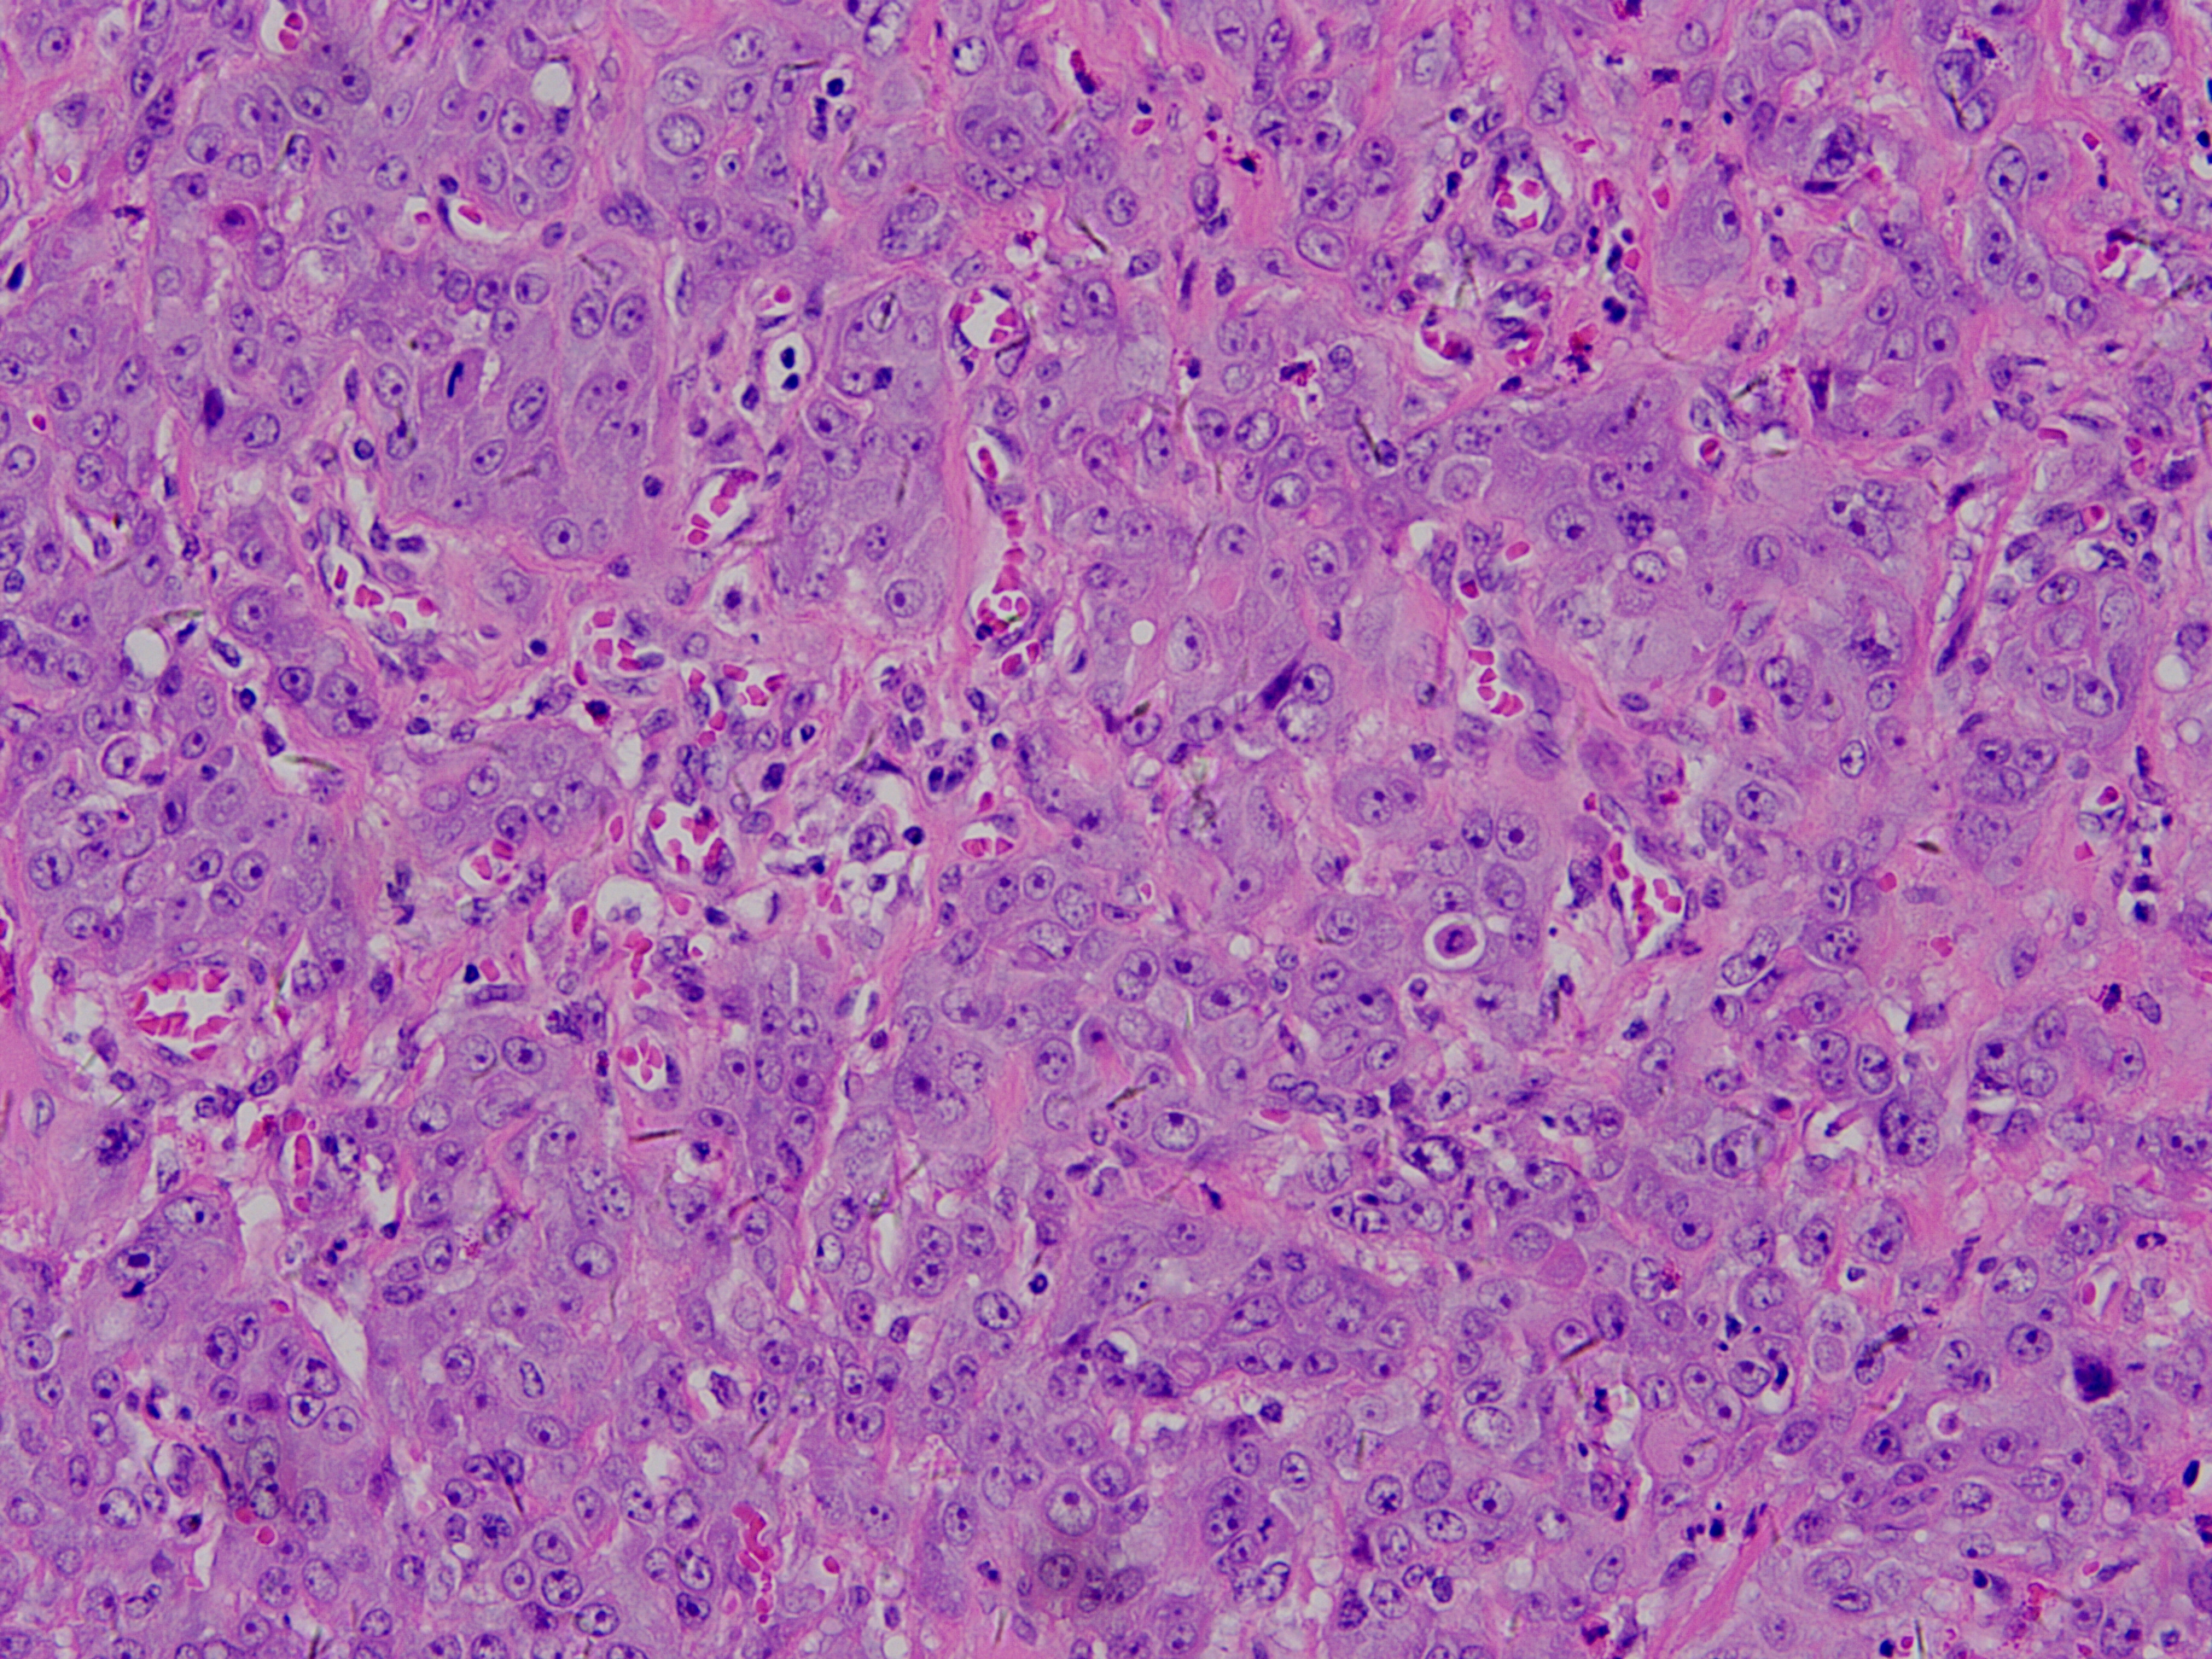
Image 1: H&E stain, ×200.
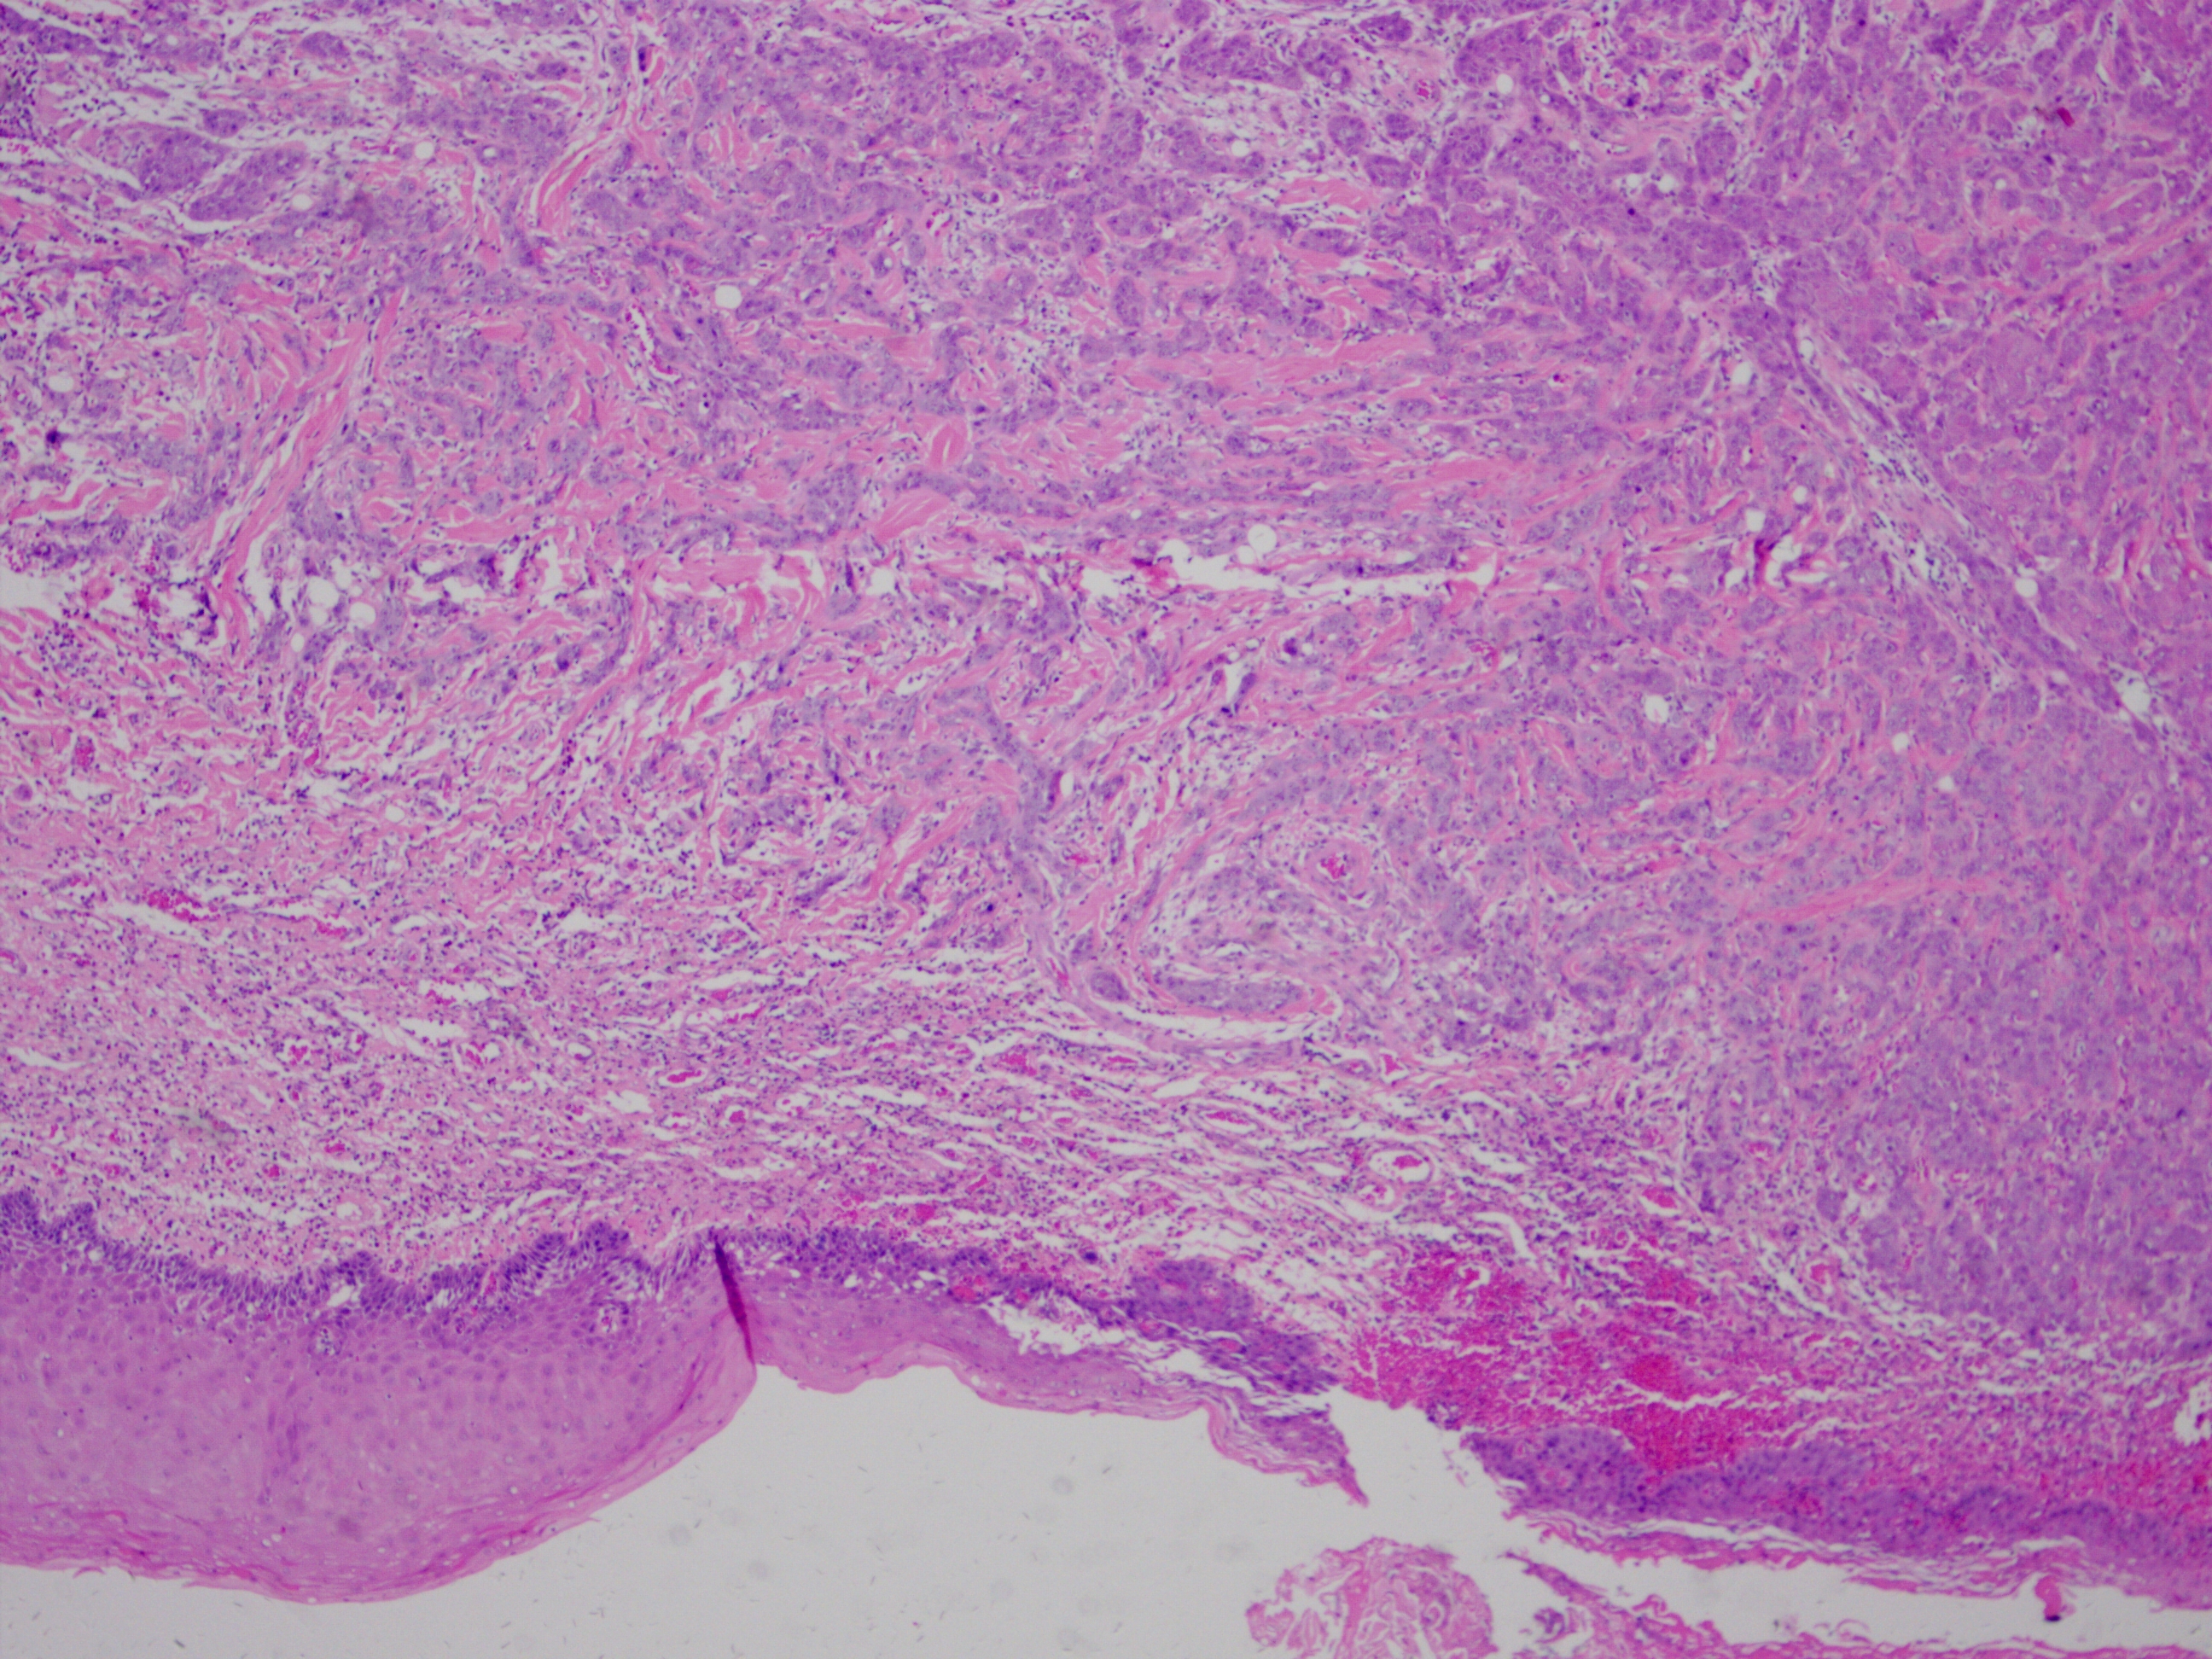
Image 2: H&E stain, ×40.
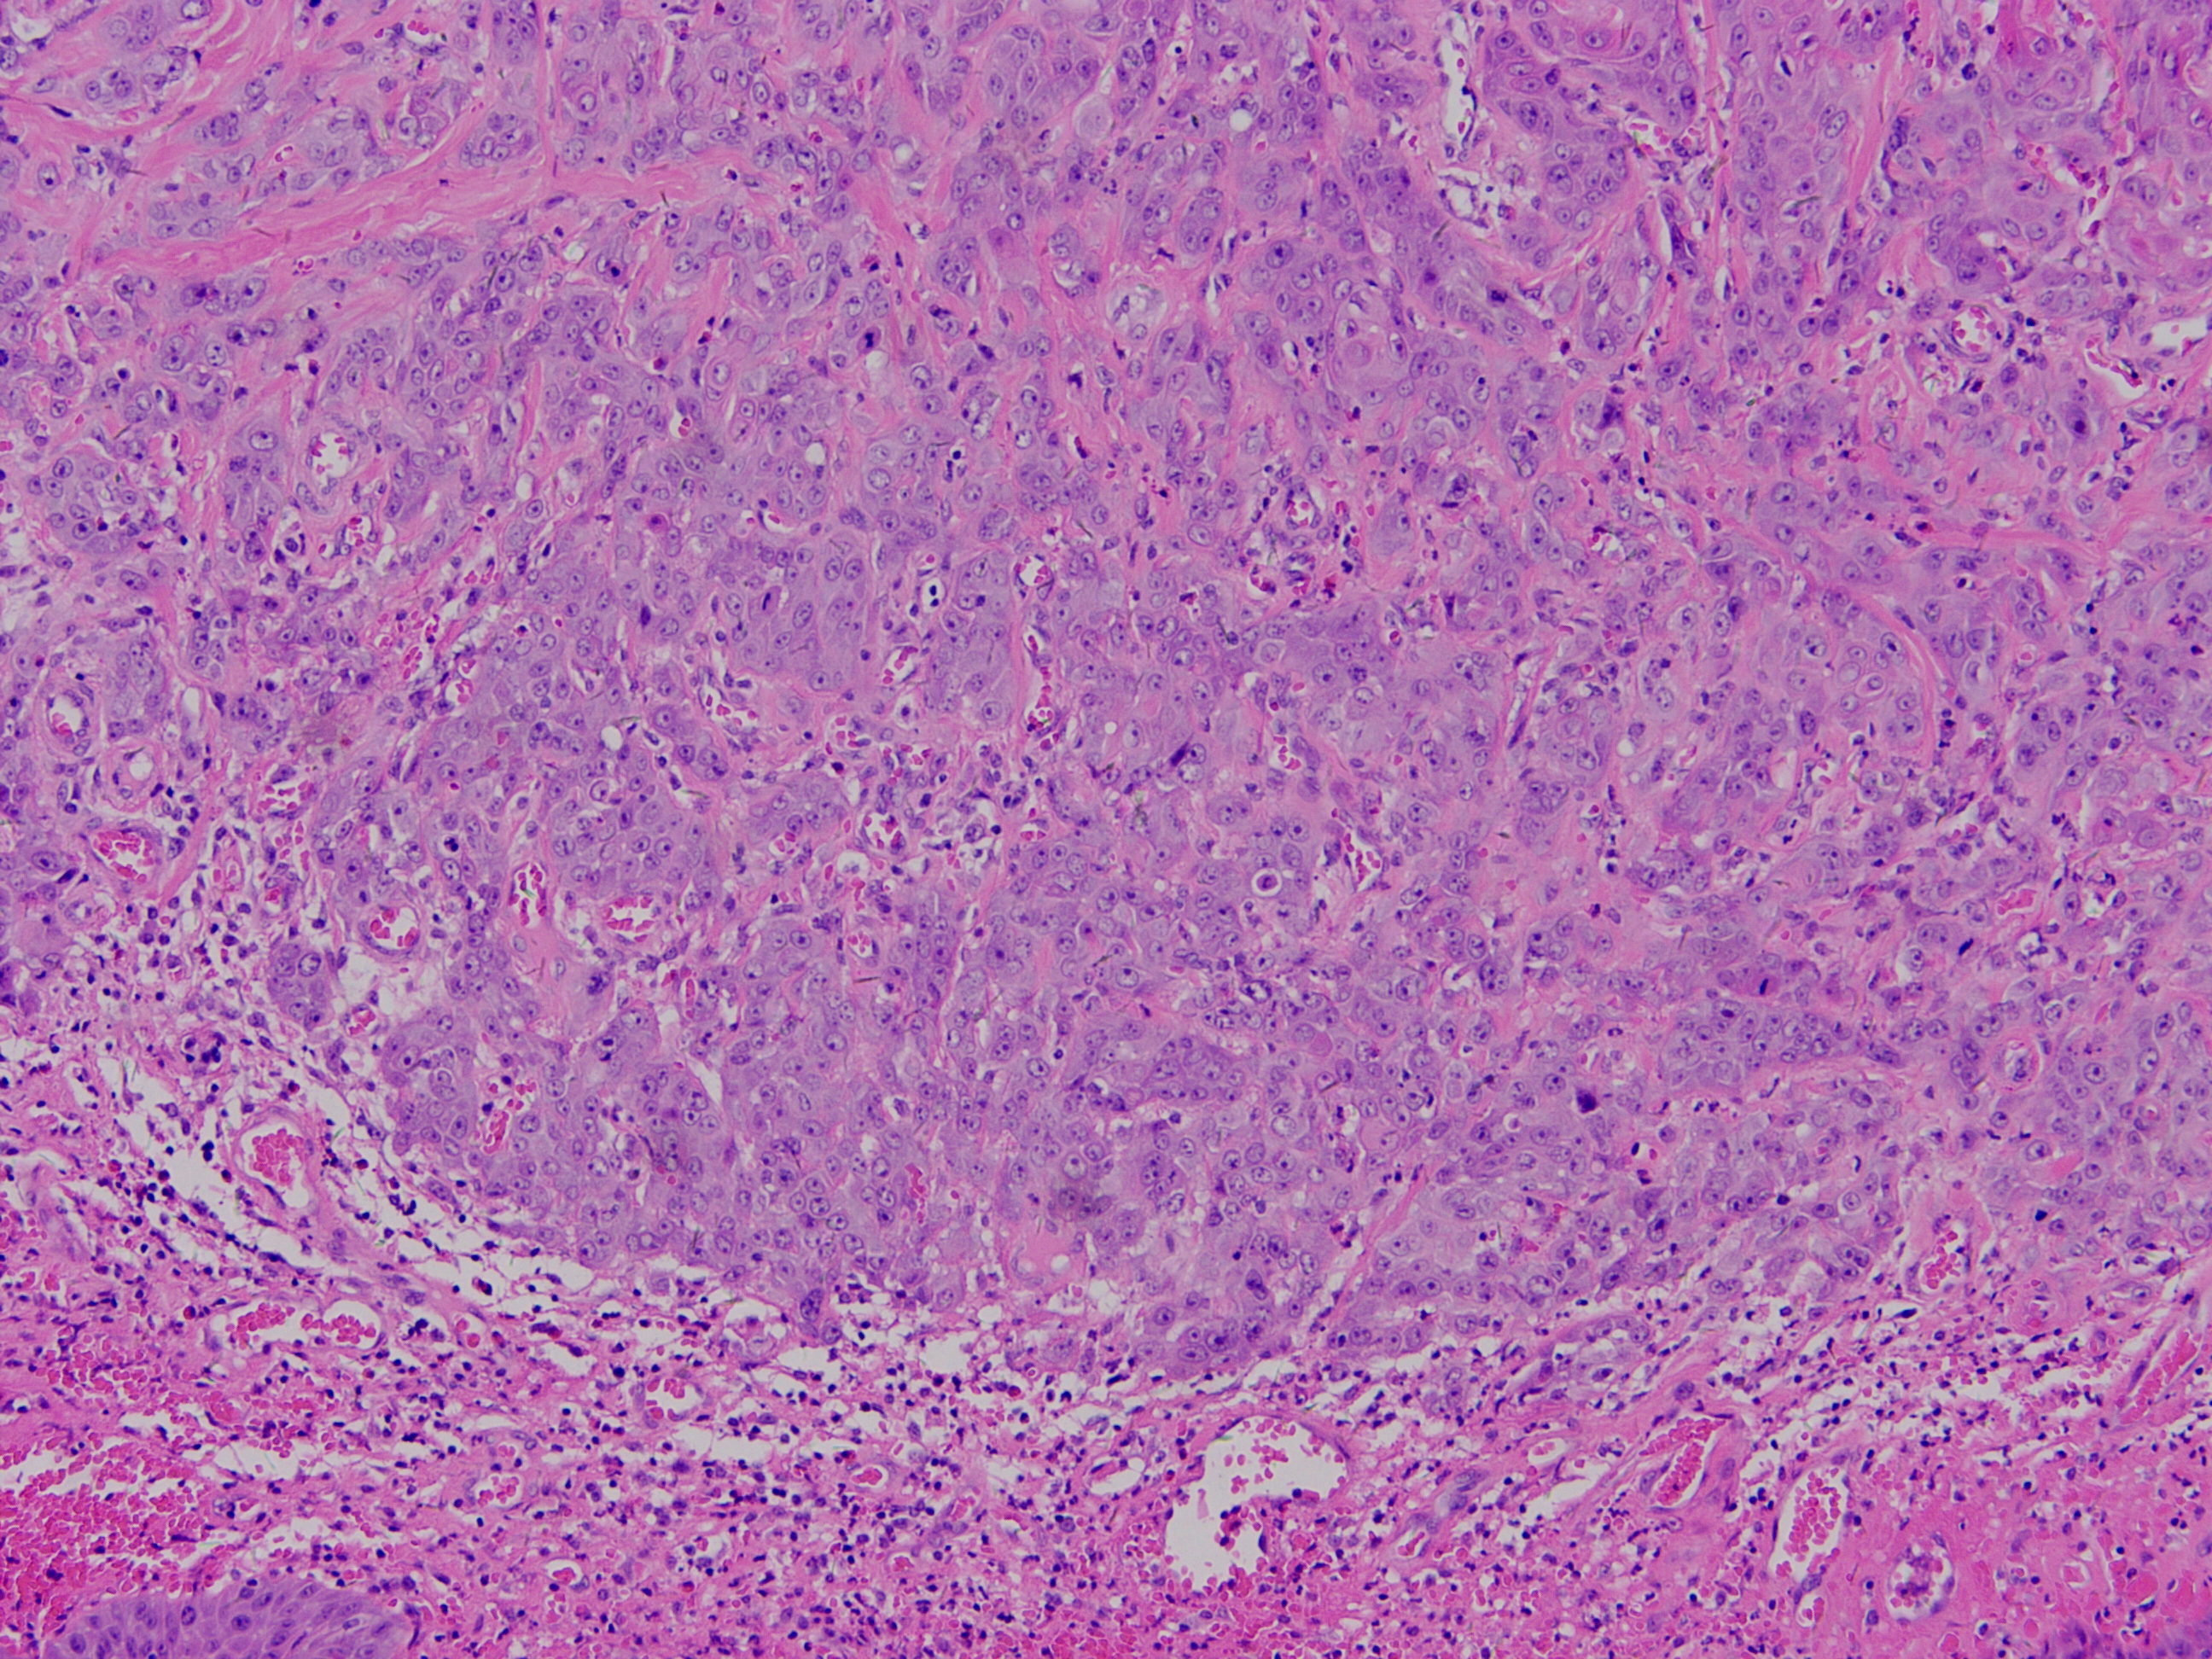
Image 3: H&E stain, ×100.
Formalin-fixed, paraffin-embedded tissue from the inner cheek, stained with H&E; three views of one area from the tumor.
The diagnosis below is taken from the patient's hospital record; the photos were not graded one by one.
The recorded diagnosis is poorly differentiated oral squamous cell carcinoma.